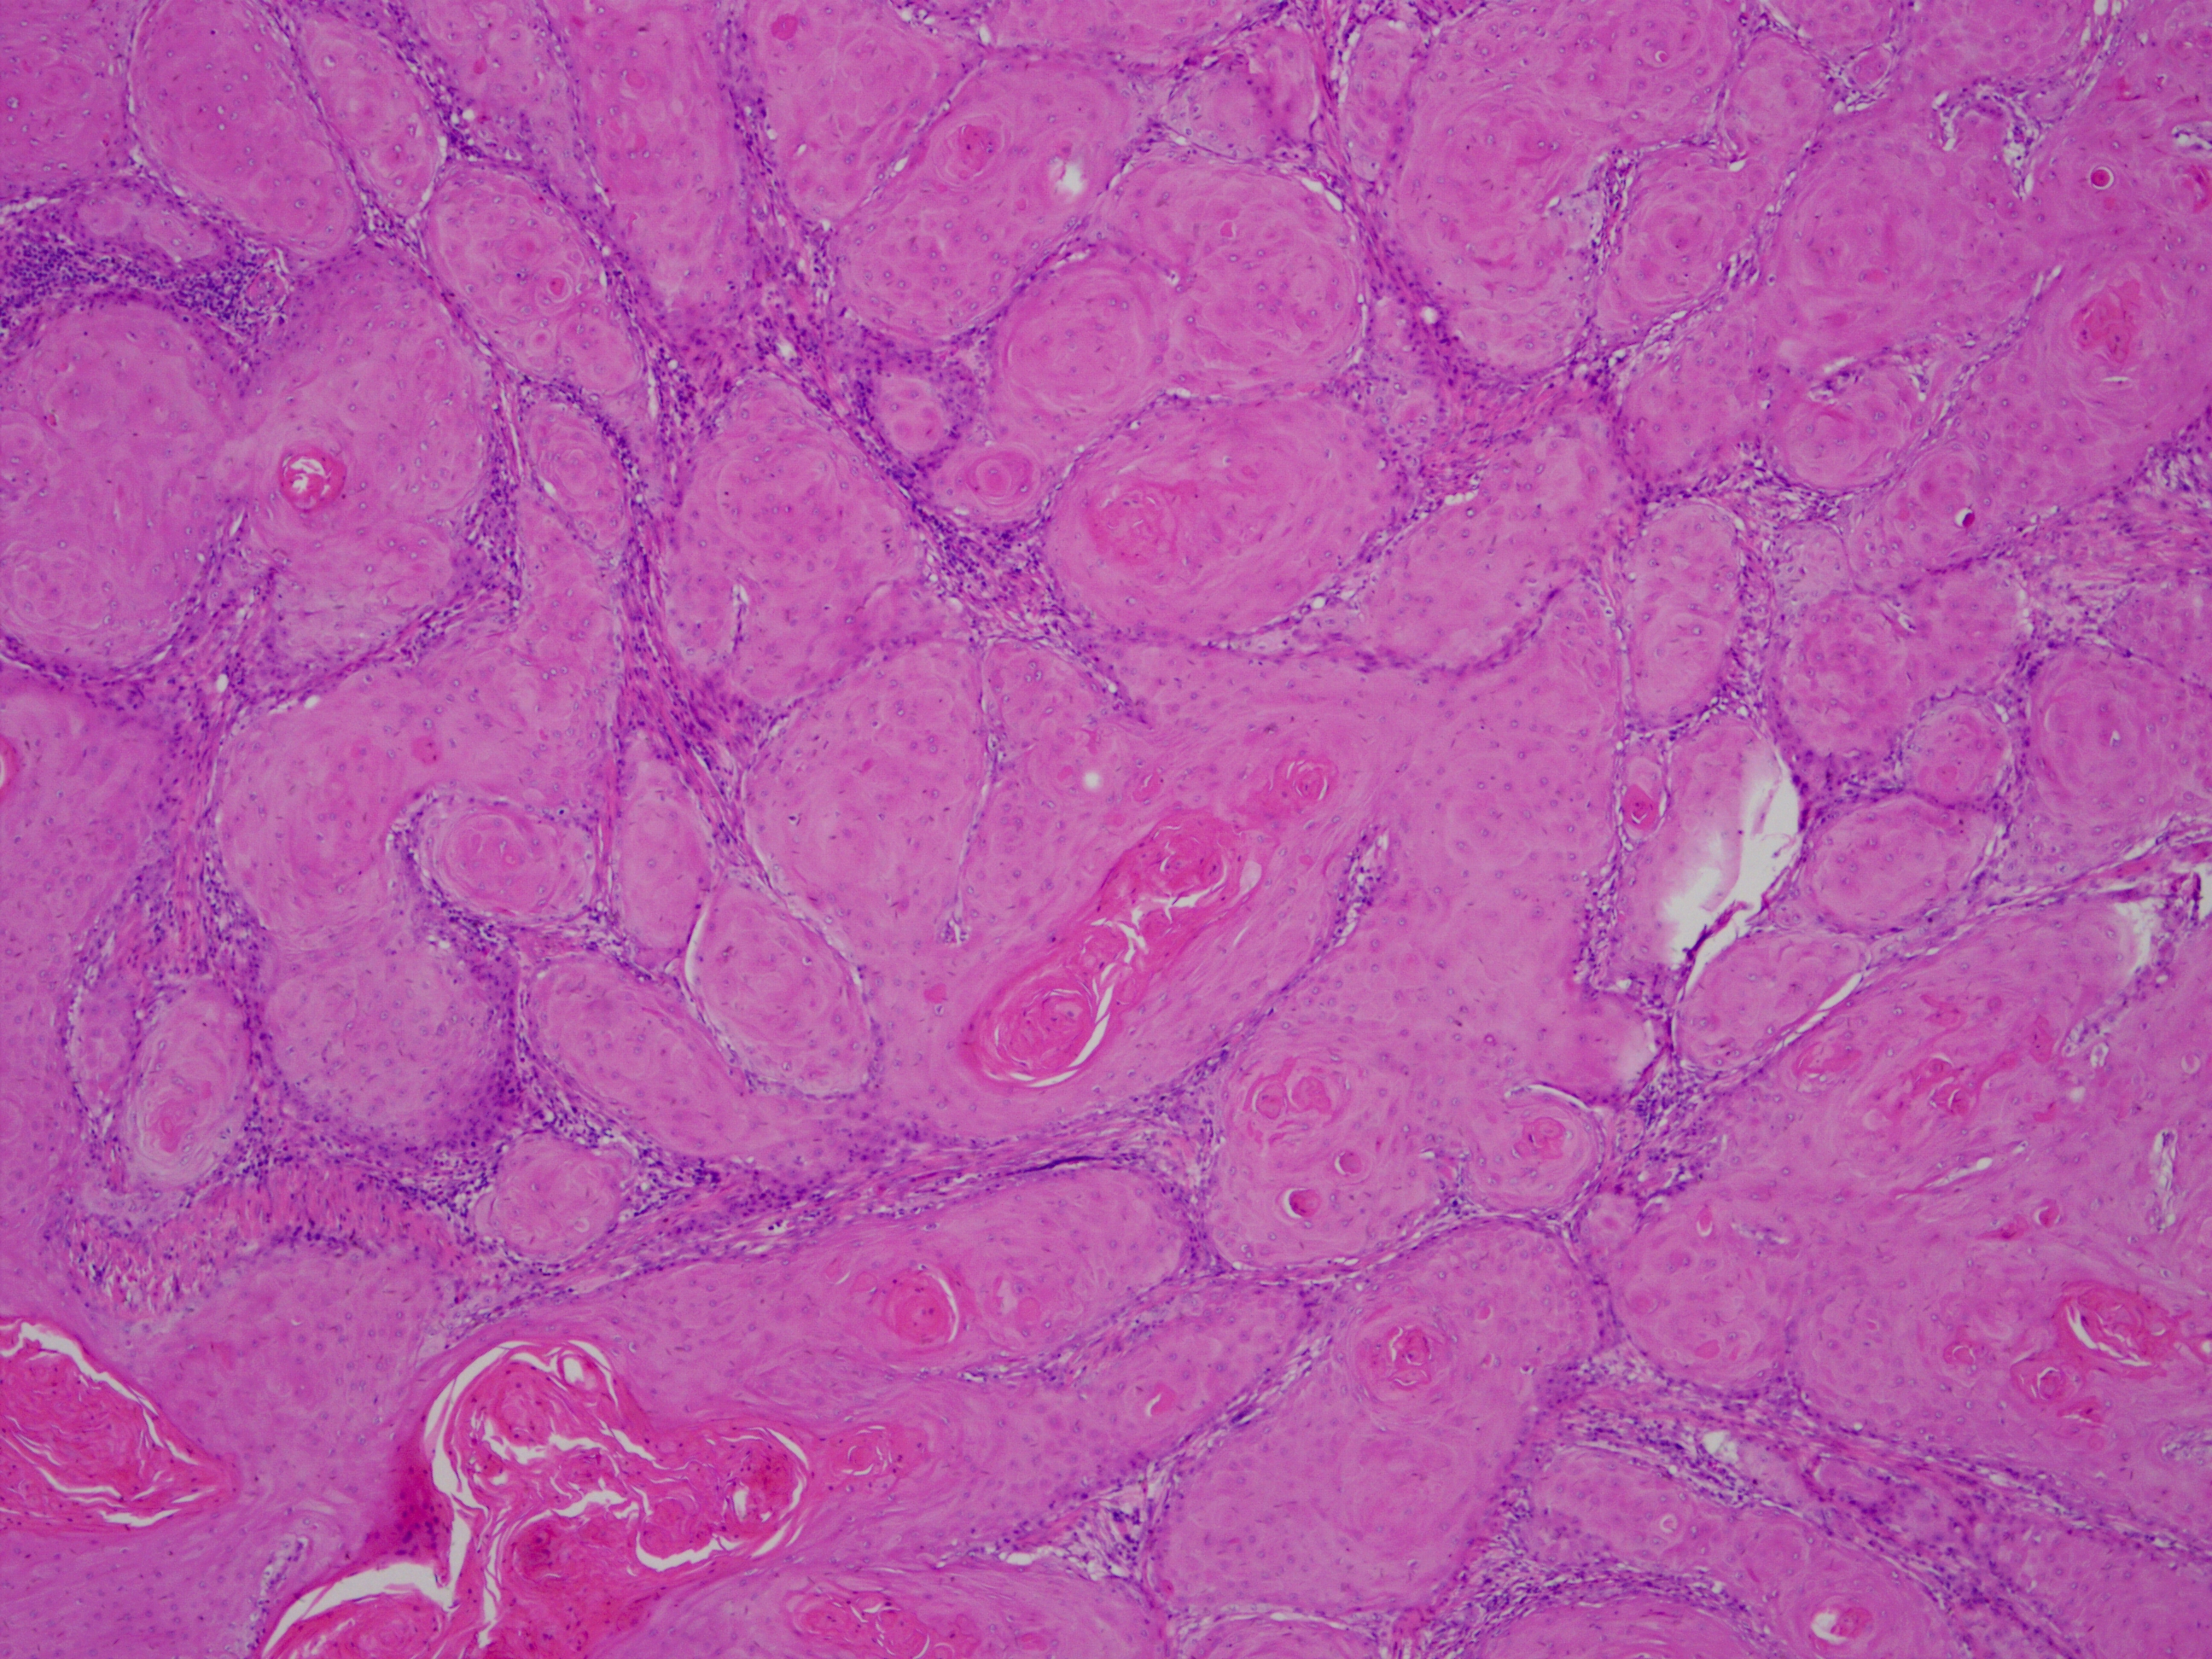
Figure 1. H&E, 4× objective.
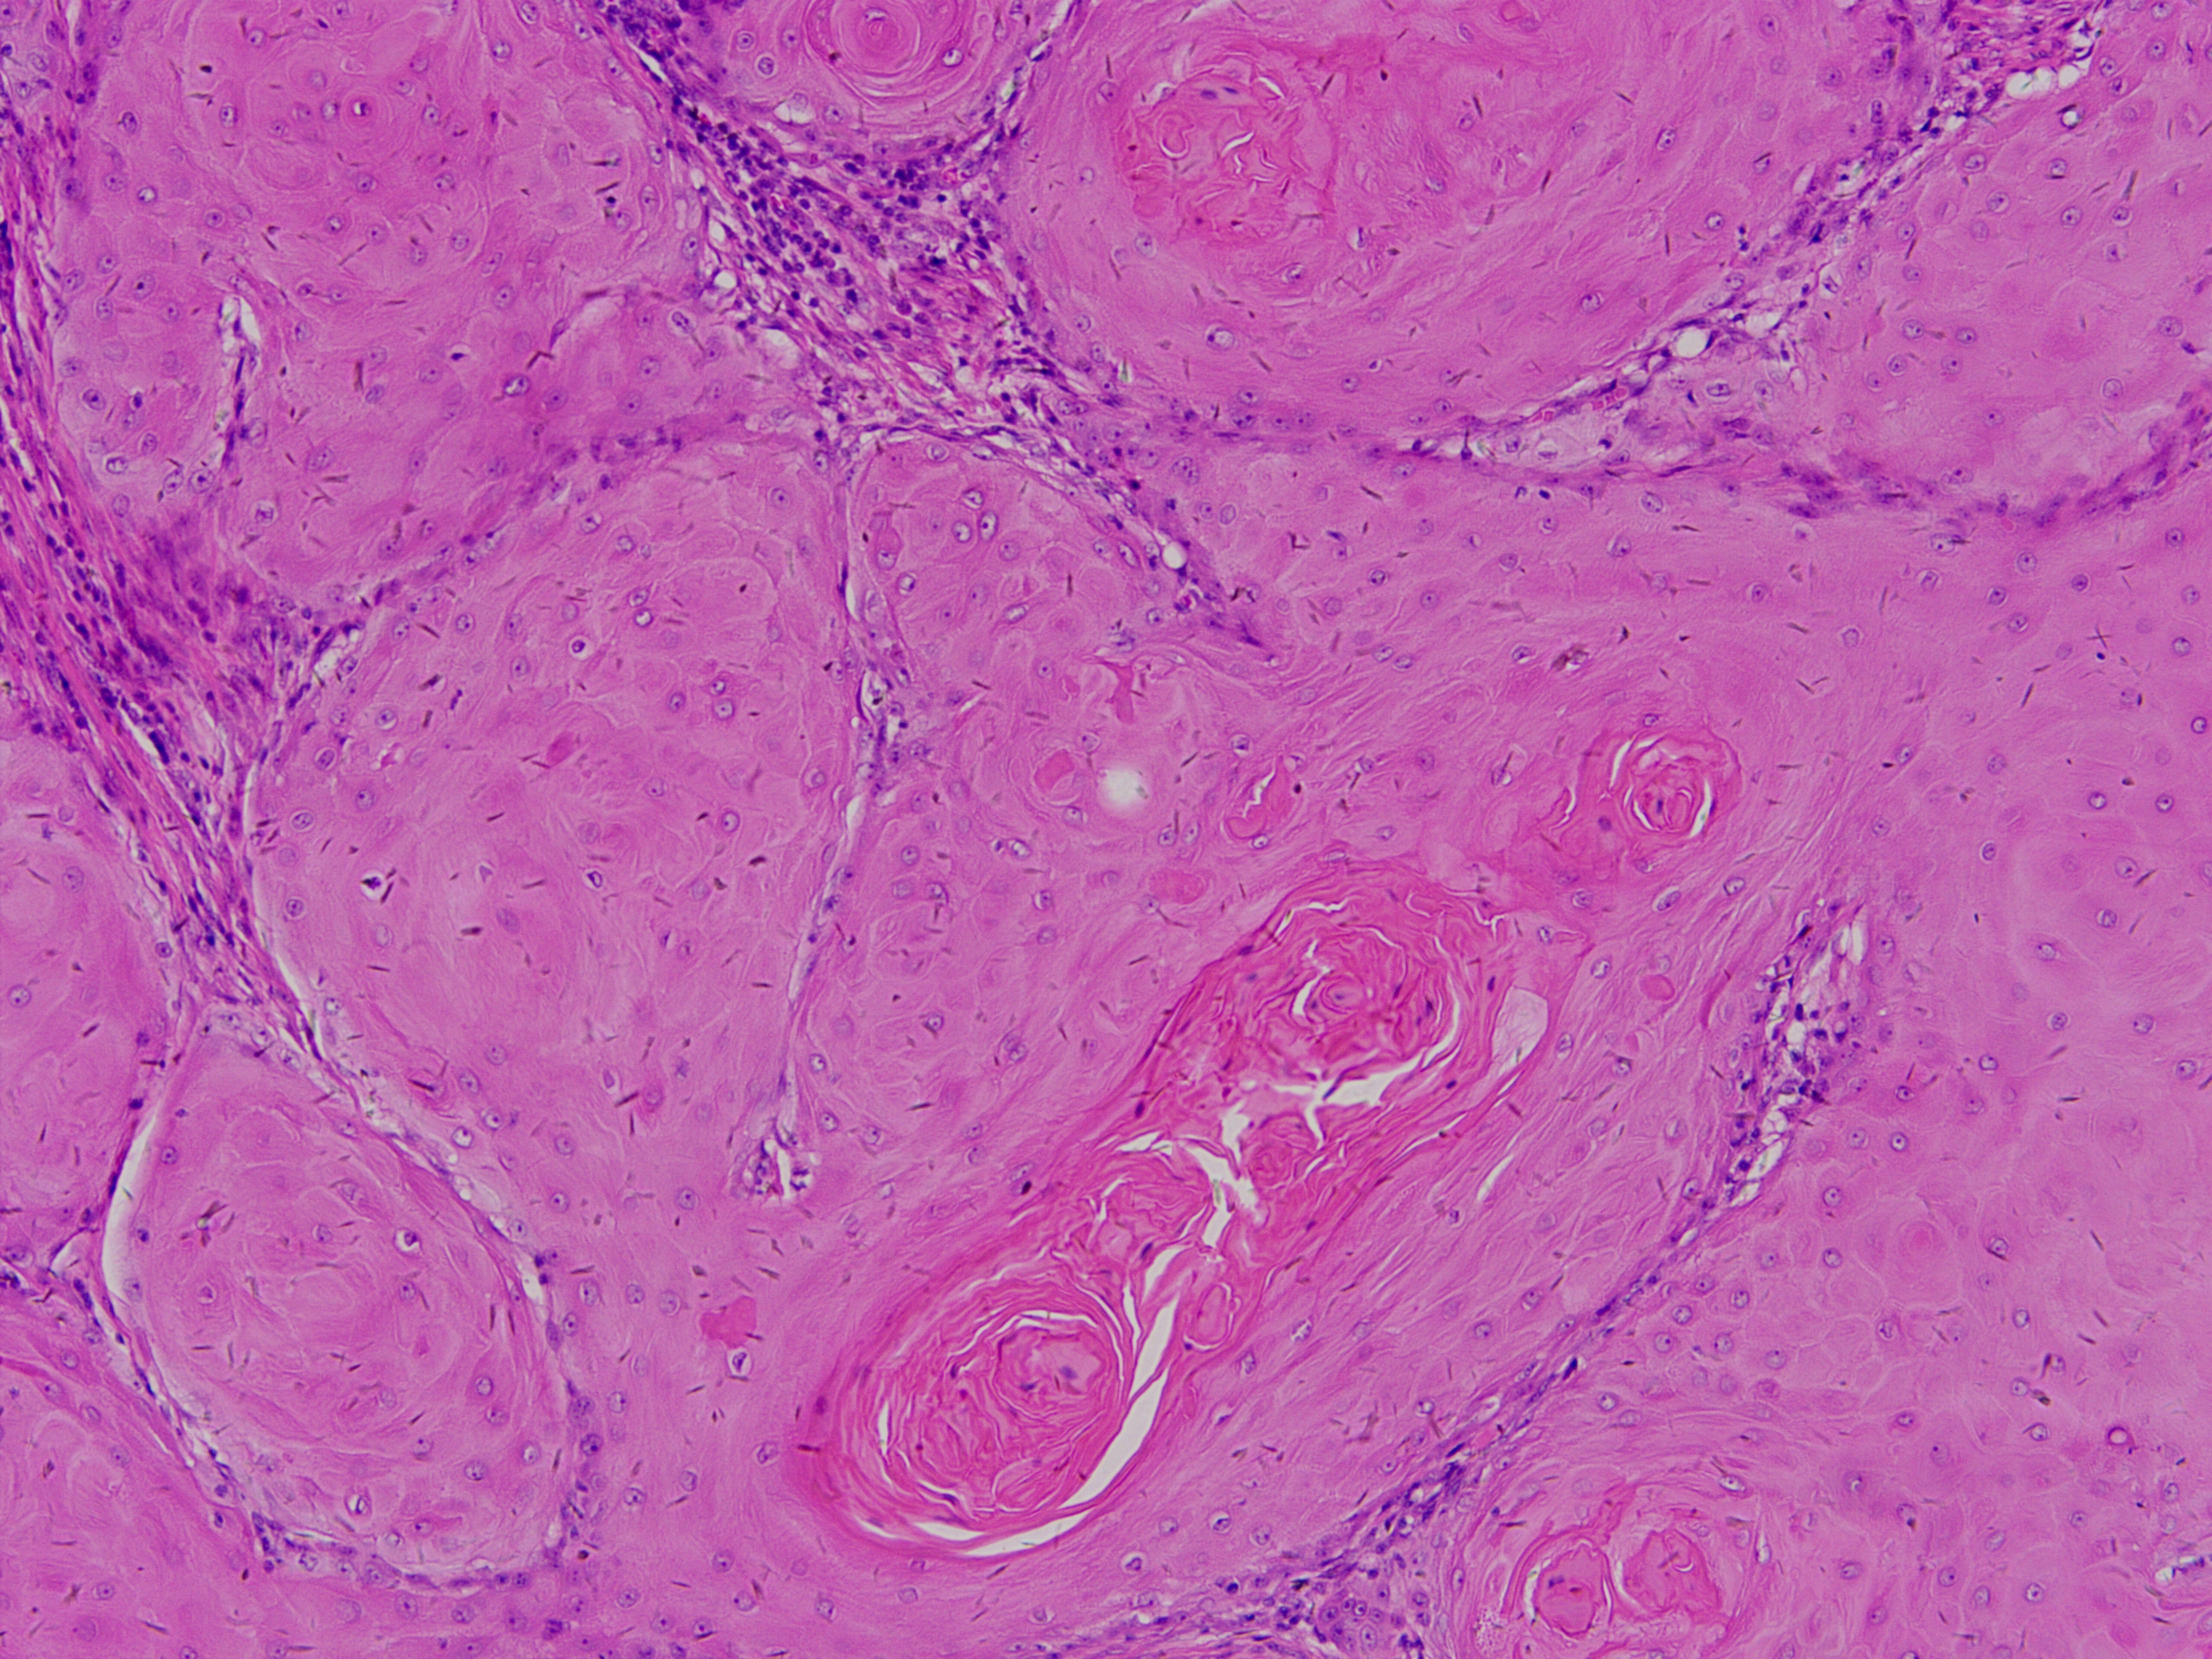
Figure 2. H&E, 10× objective.
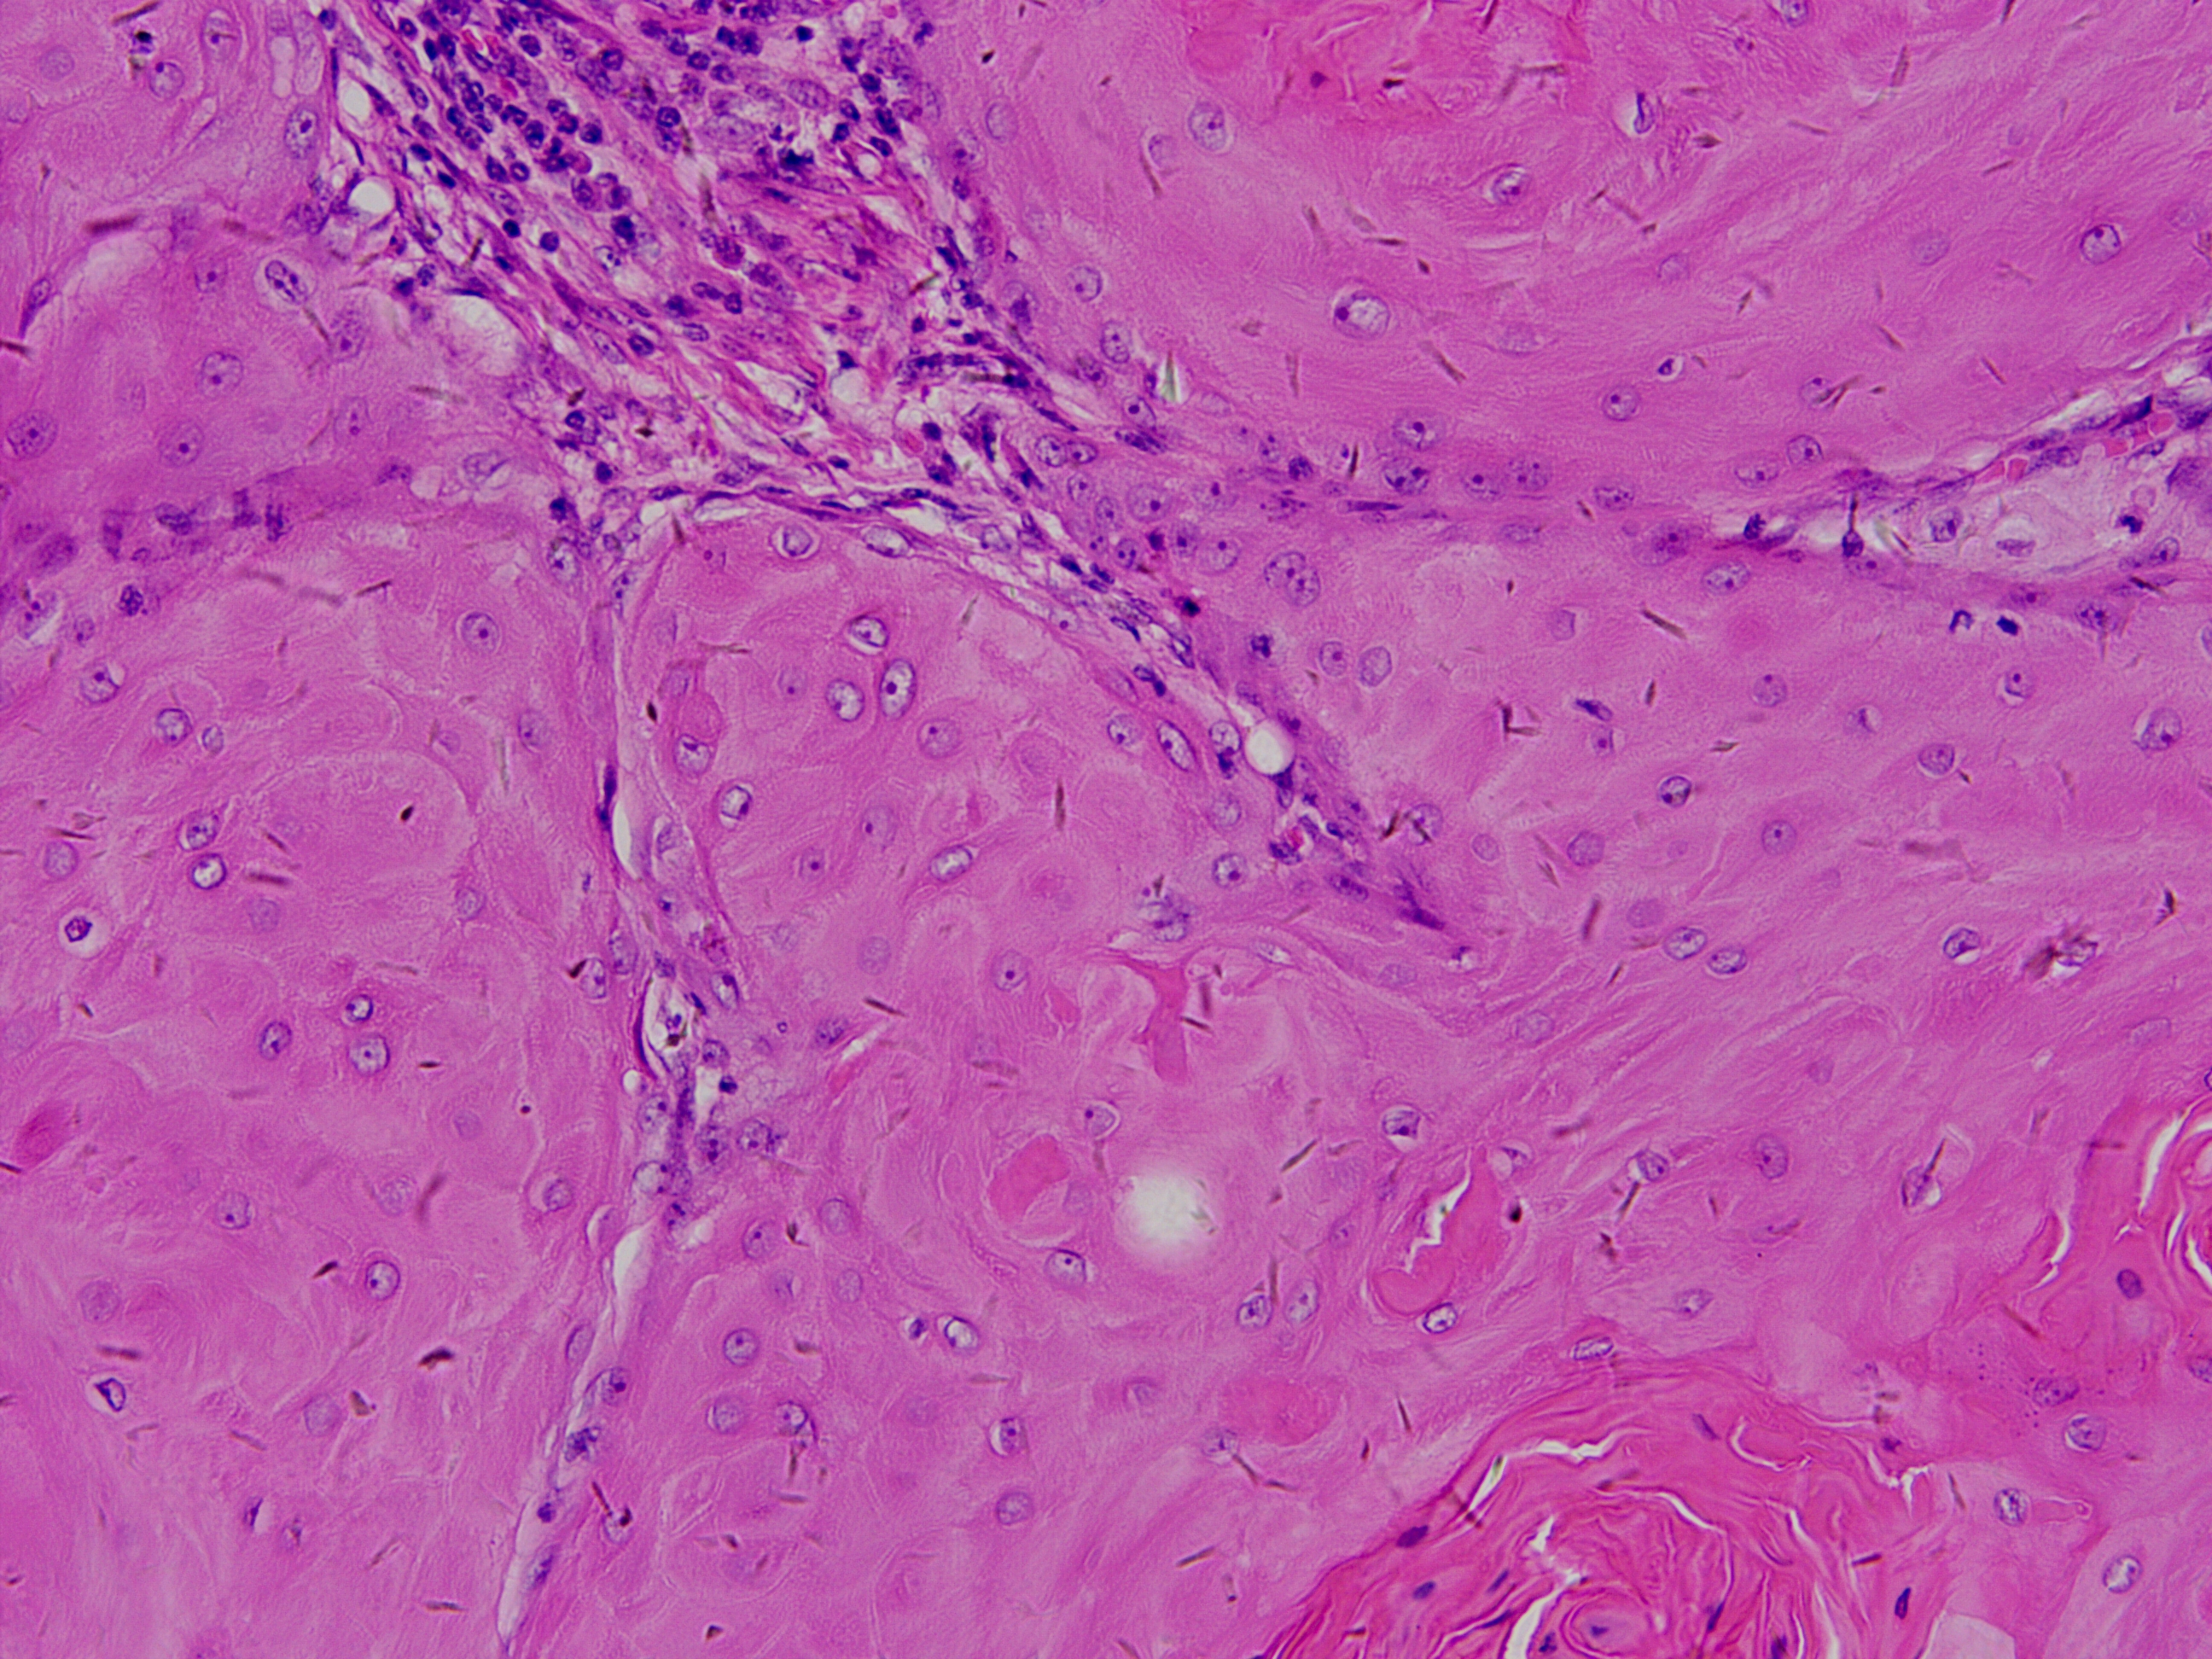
Figure 3. H&E, 20× objective.
Light microscopy, hematoxylin and eosin stain, tissue from the tongue. In view is the central part of the tumor.
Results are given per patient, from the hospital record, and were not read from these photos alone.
The diagnosis is moderately differentiated squamous cell carcinoma (G2). There is no record of perineural invasion, vascular invasion or lymph node metastasis. The surgical margin was negative.